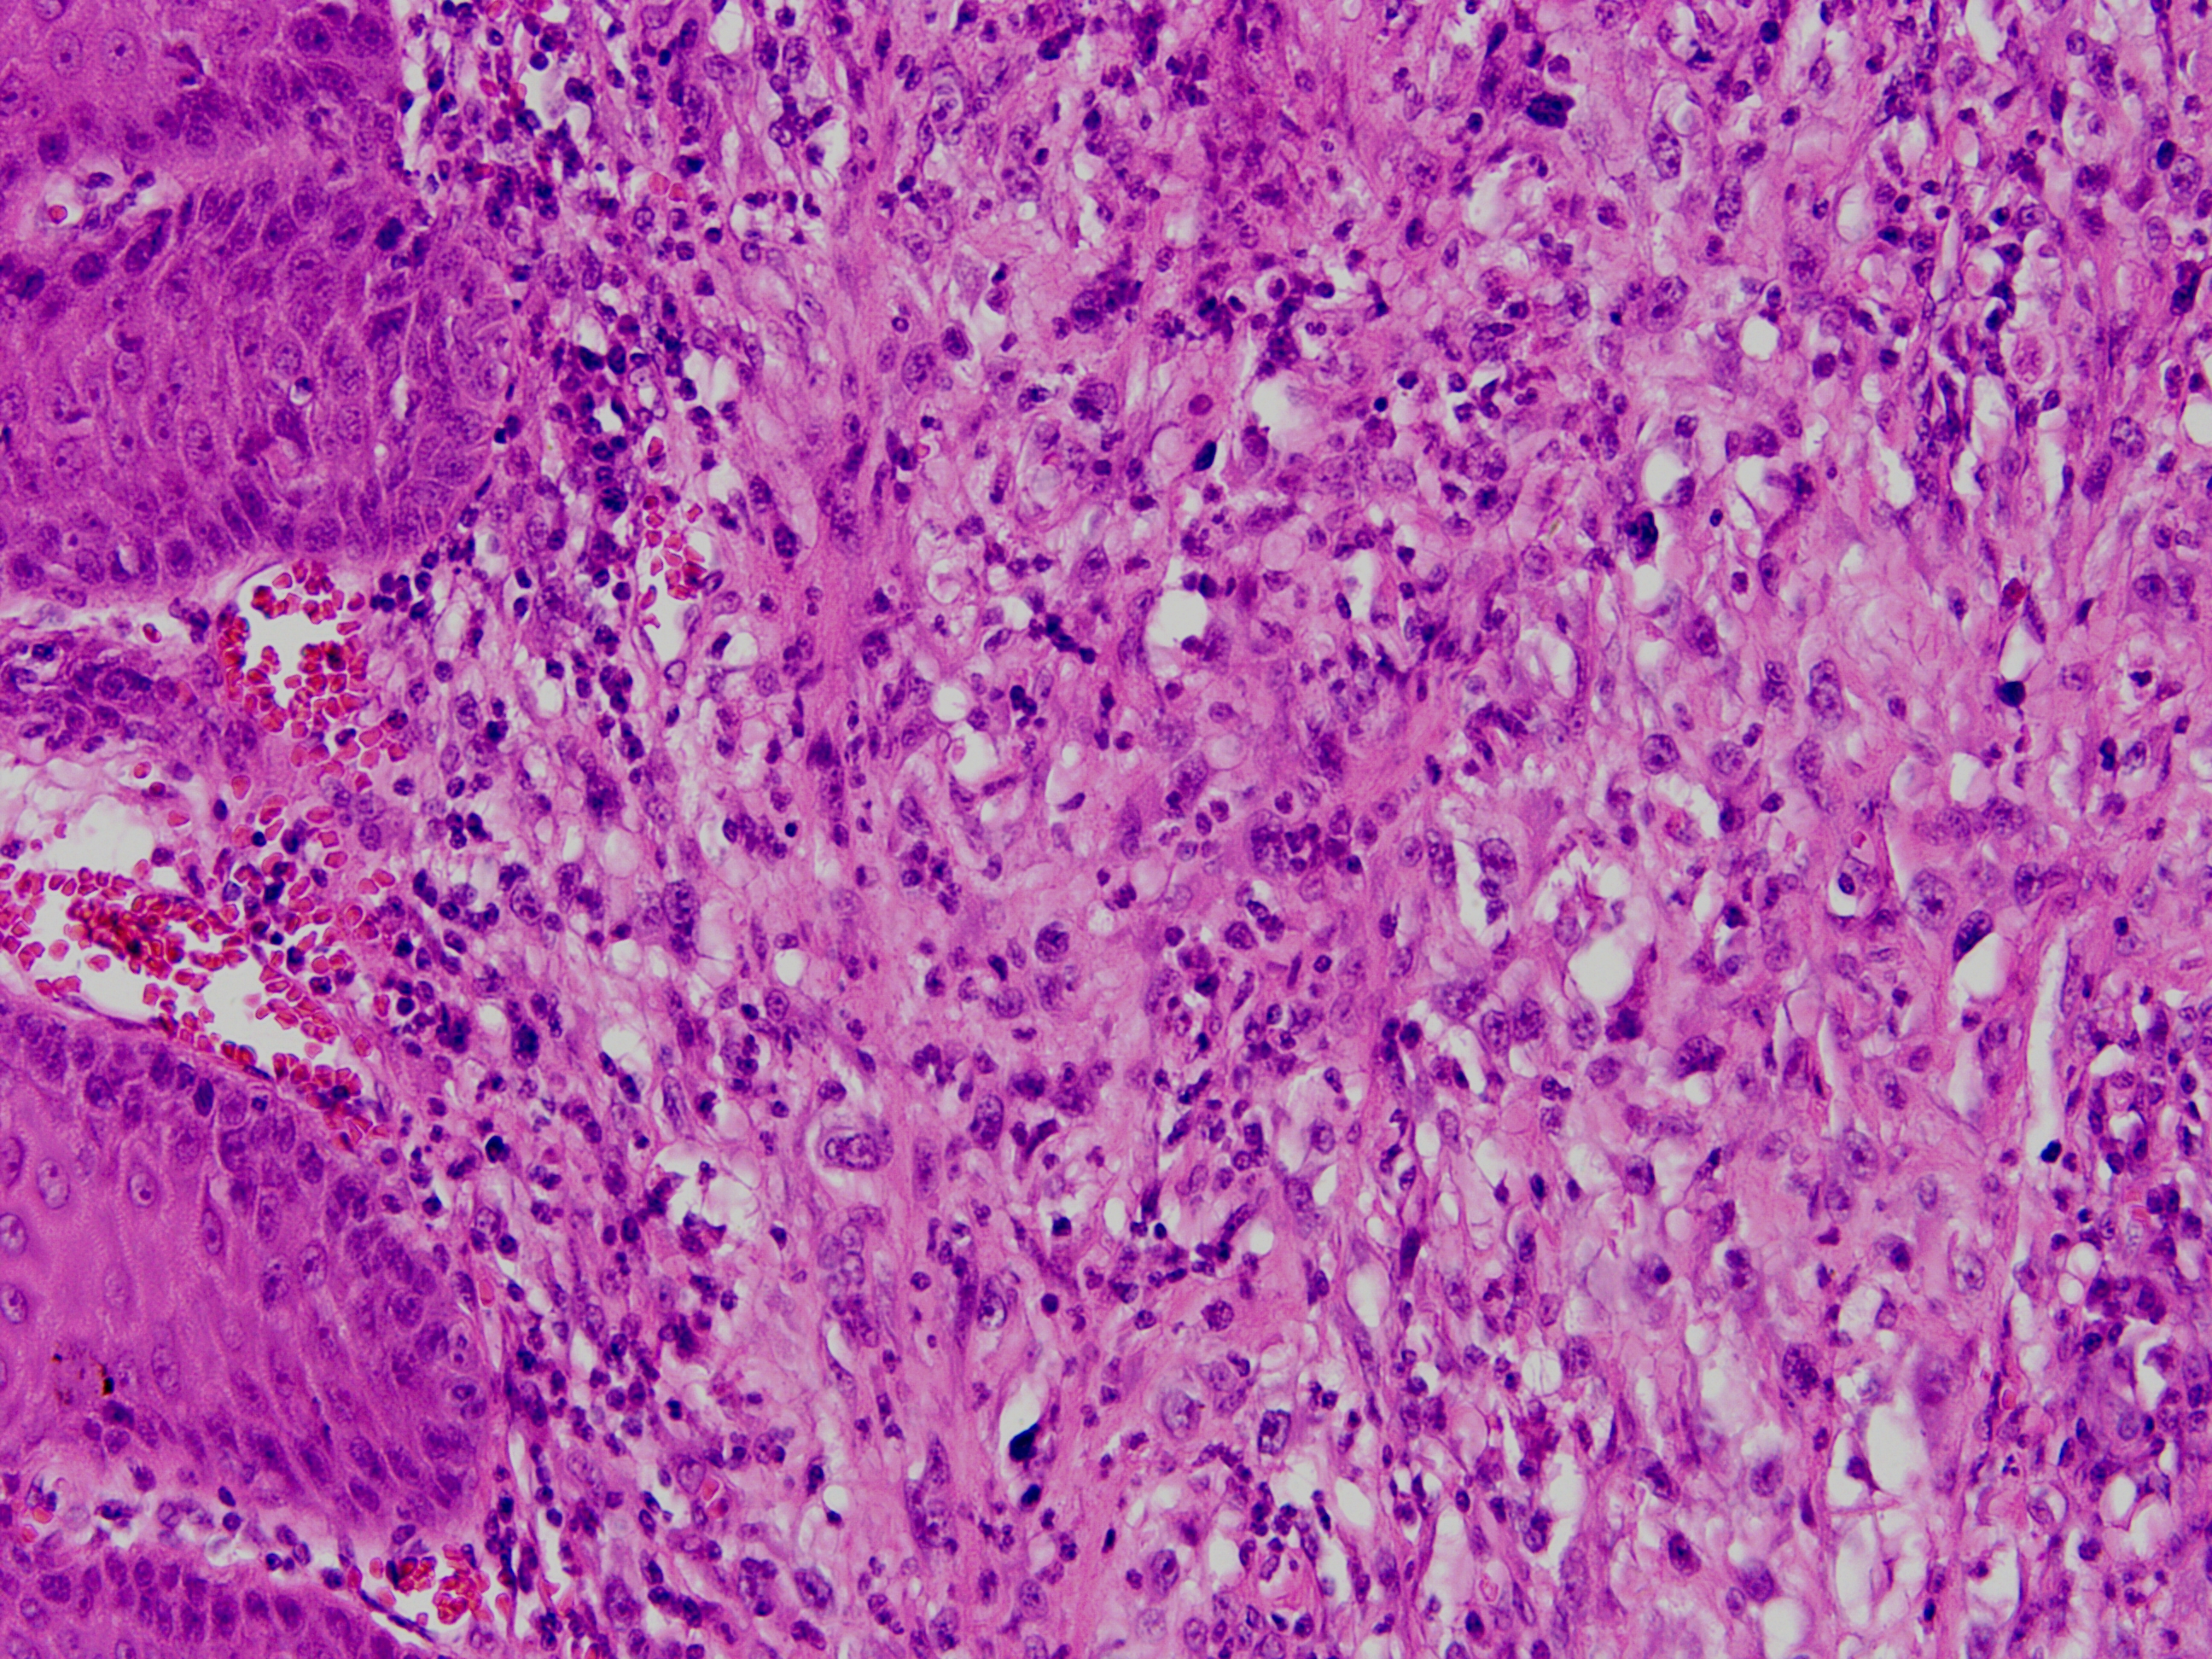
Figure 1. H&E, 20x objective.
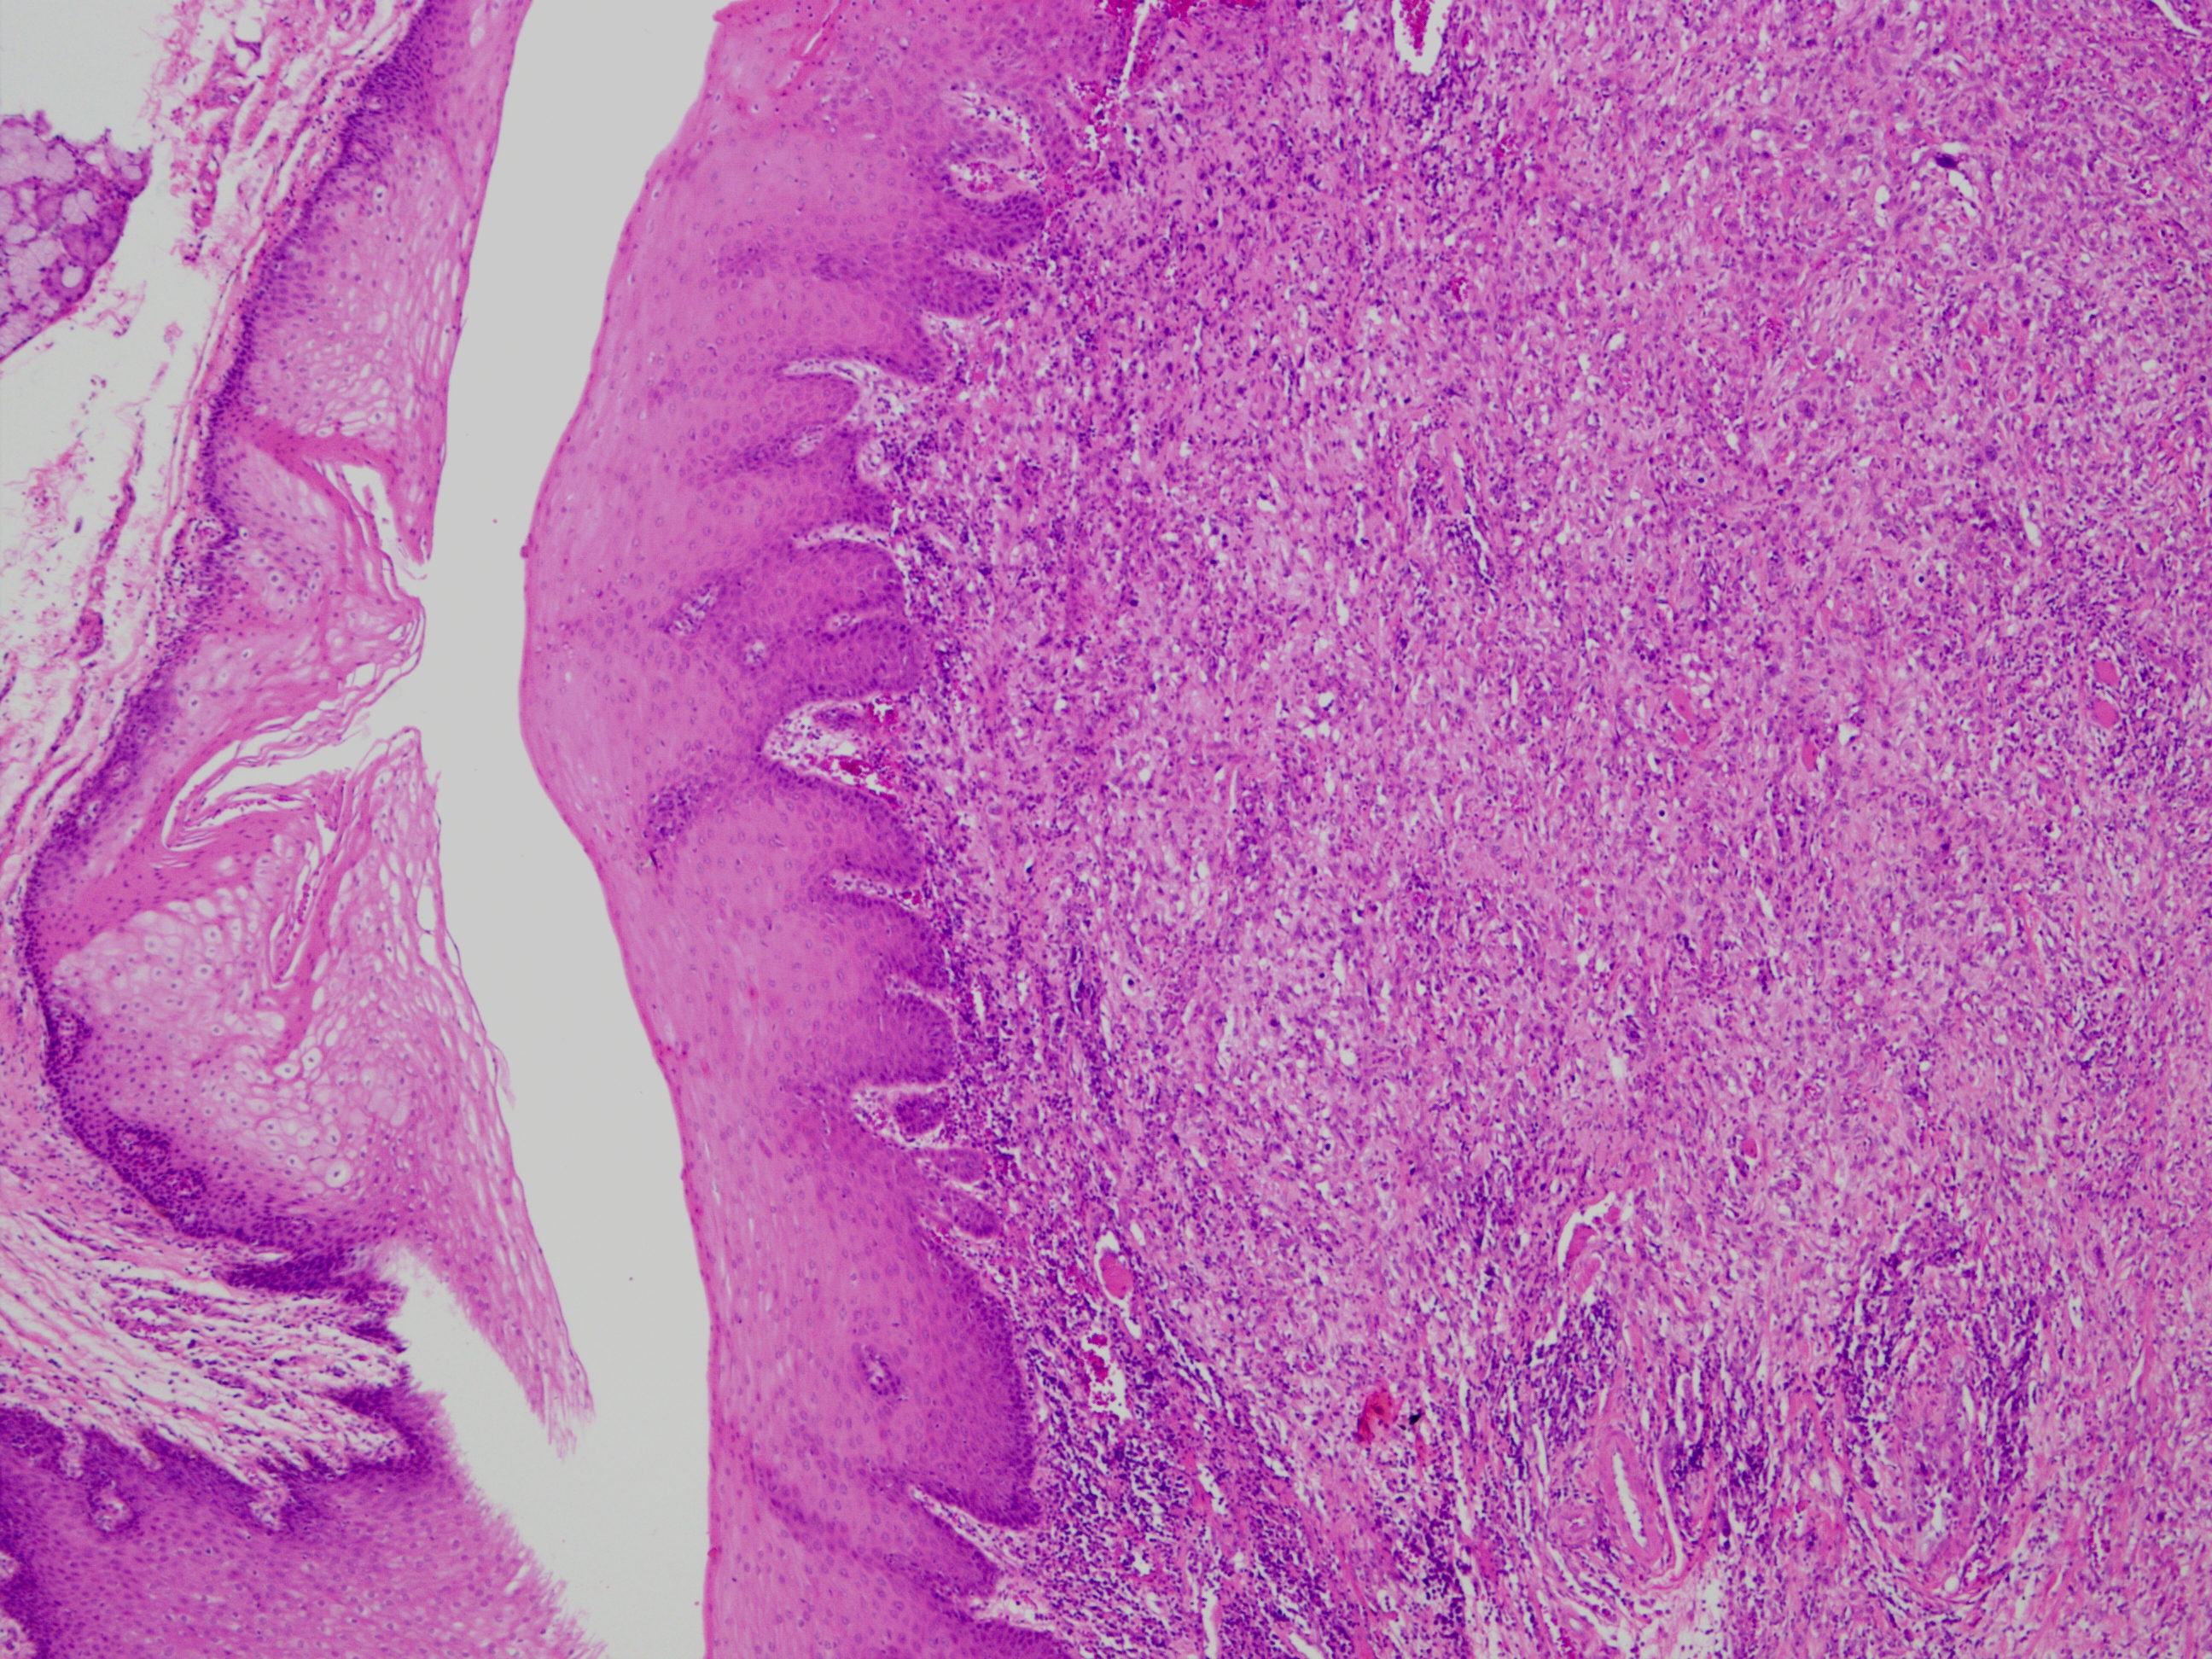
Figure 2. H&E, 4x objective.
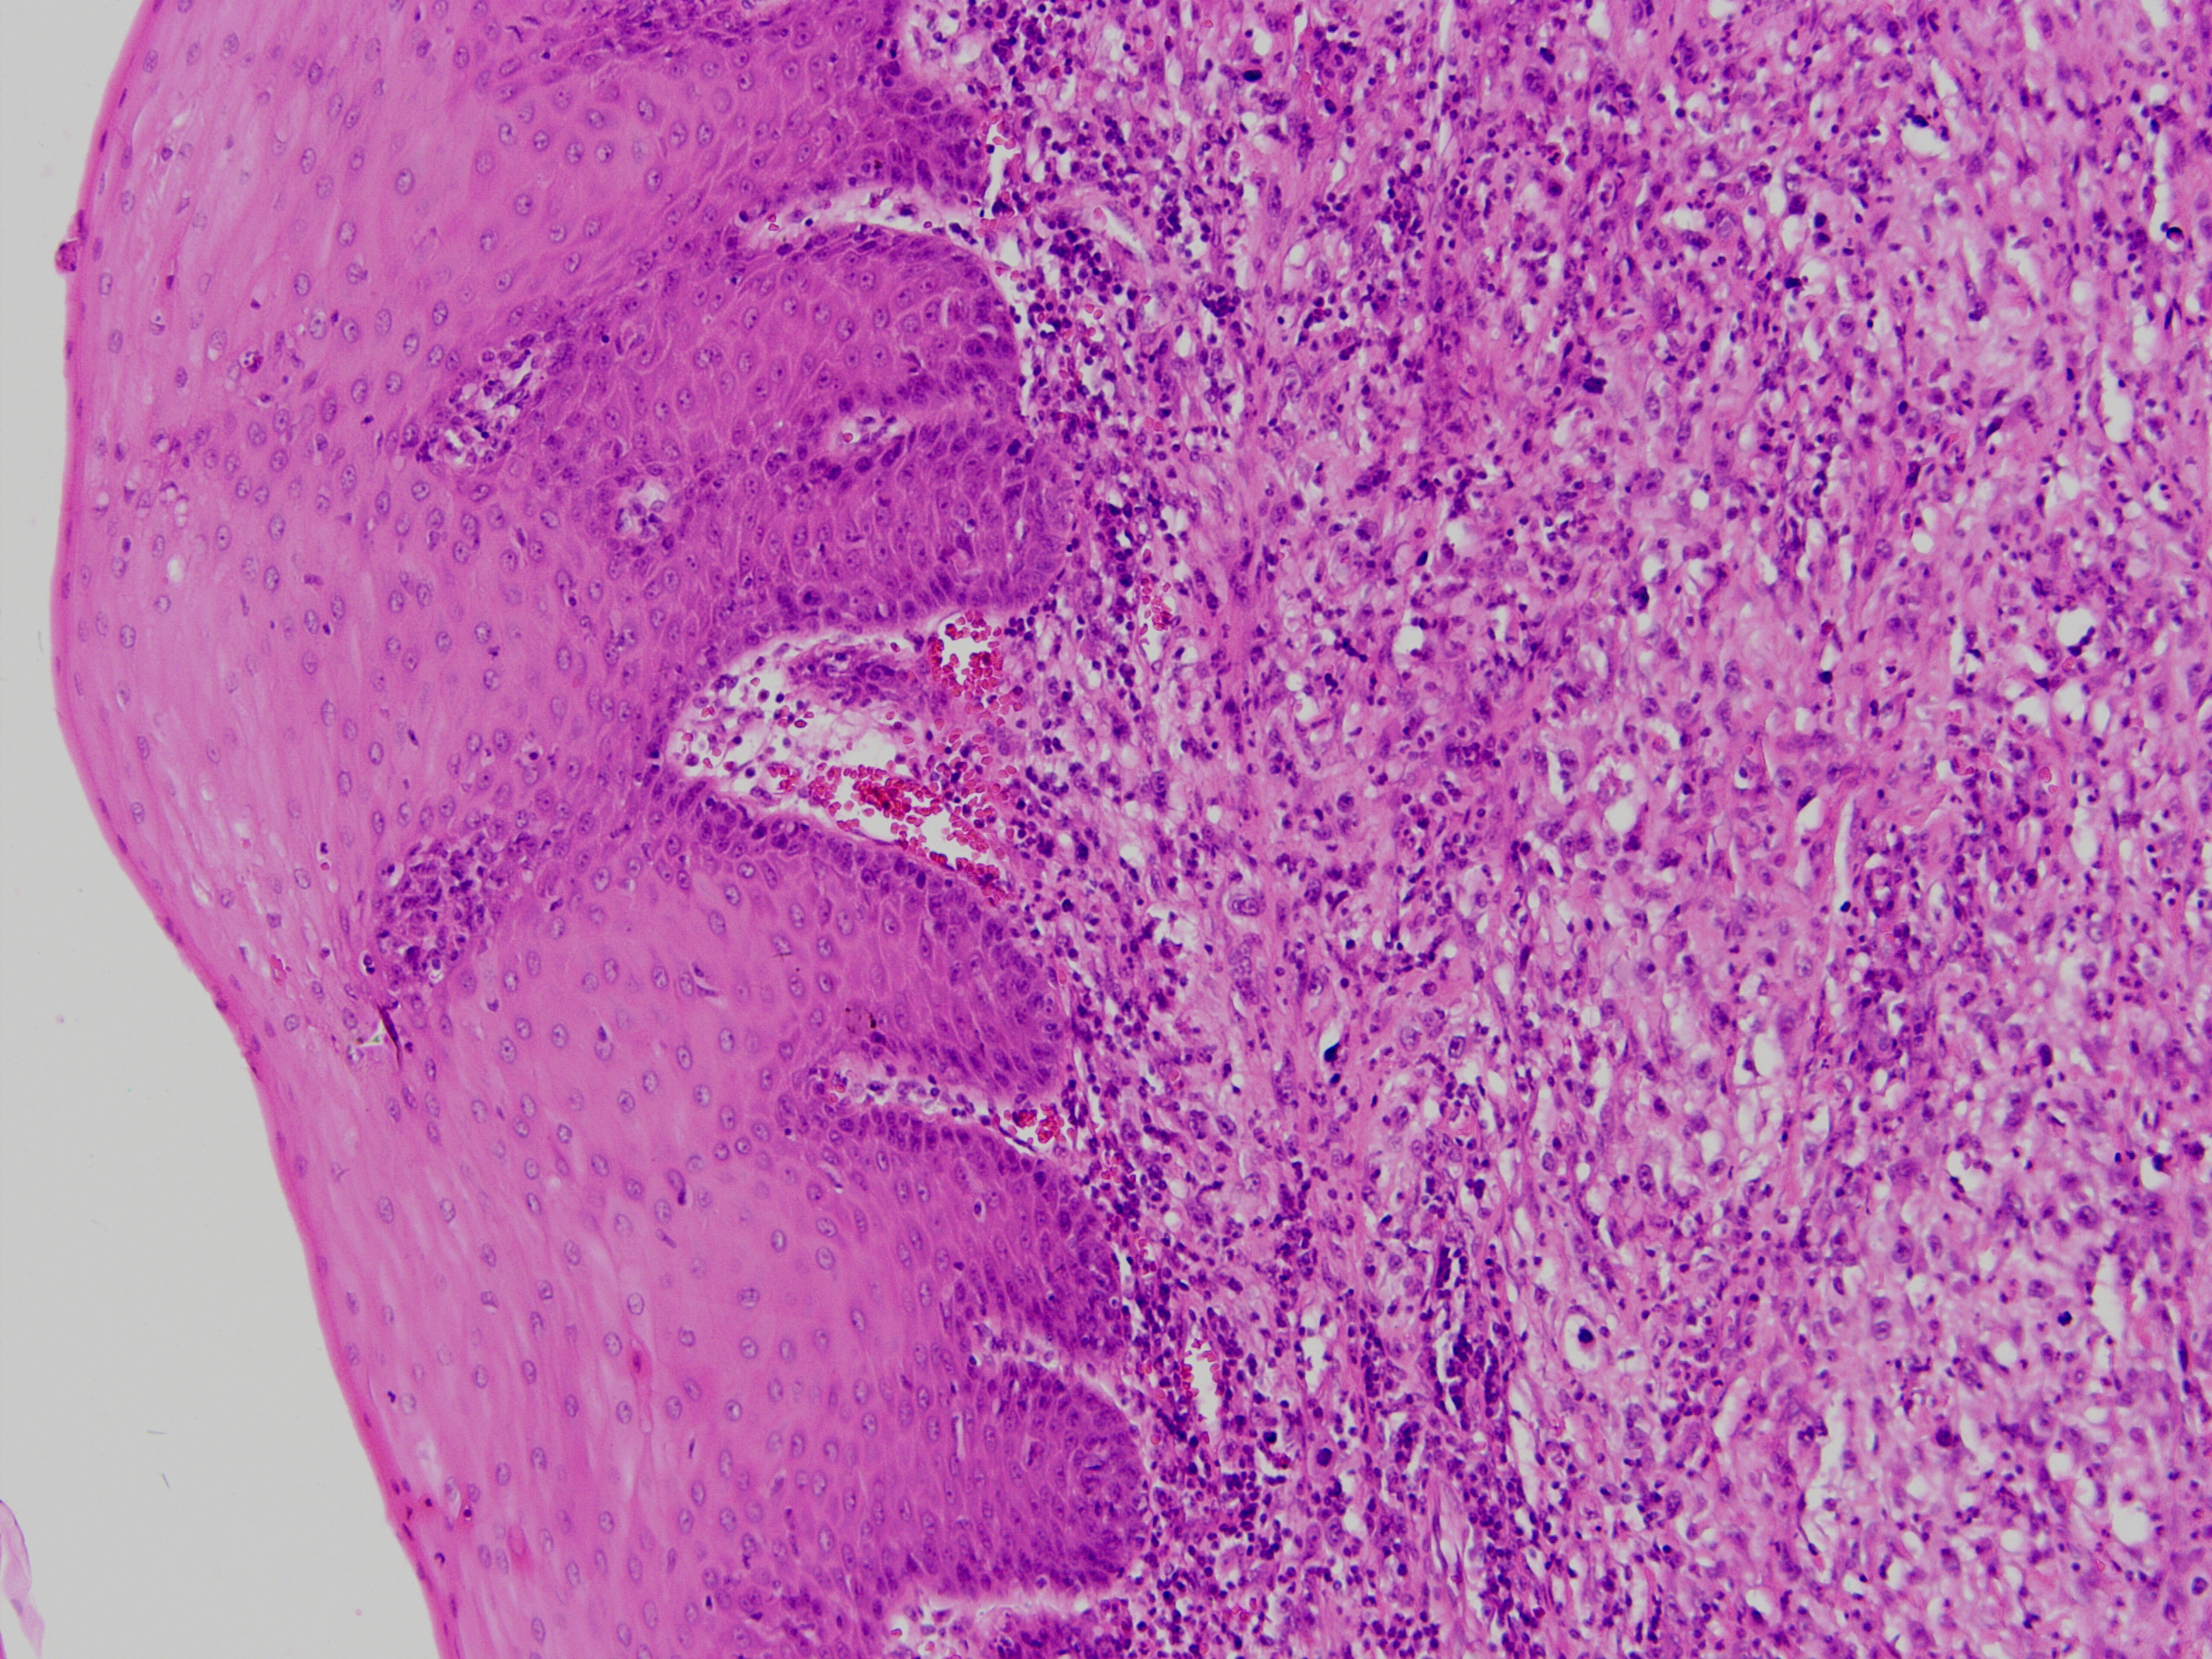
Figure 3. H&E, 10x objective.
Paraffin section from the tongue, H&E: three views of one area from the lesion.
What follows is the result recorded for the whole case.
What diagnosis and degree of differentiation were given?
Squamous cell carcinoma (SCC), poorly differentiated.